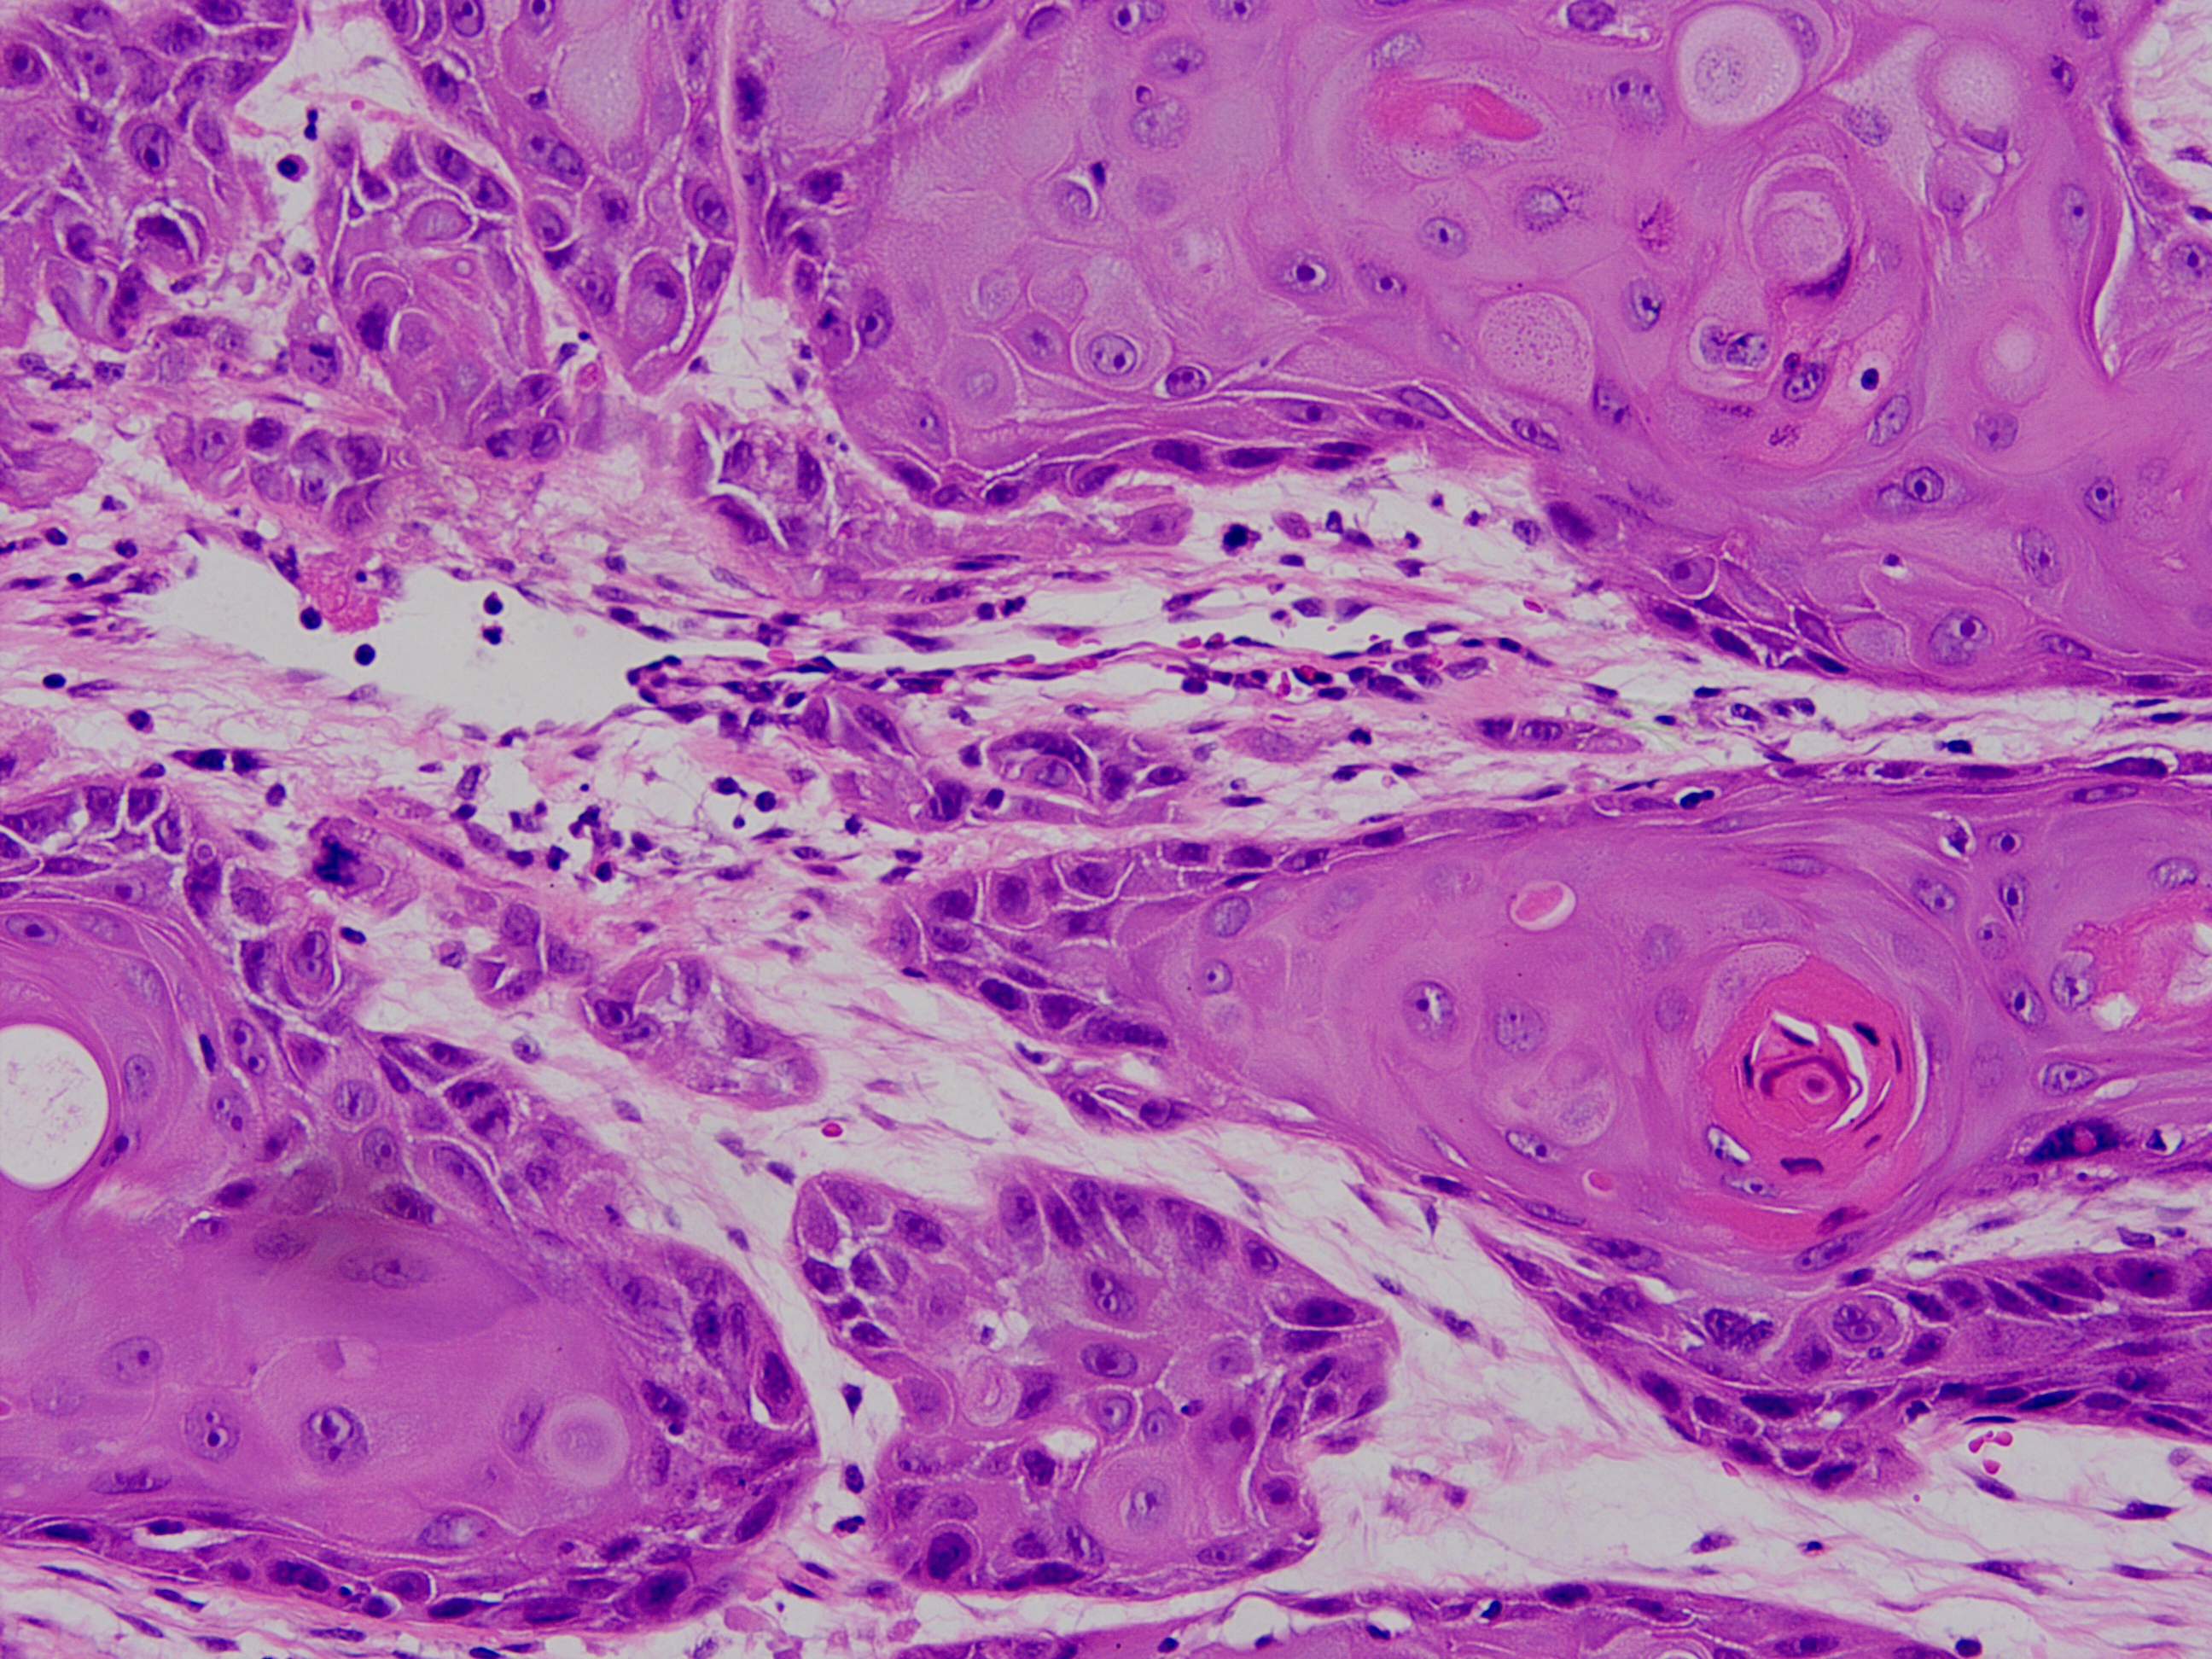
View 1: 20x objective.
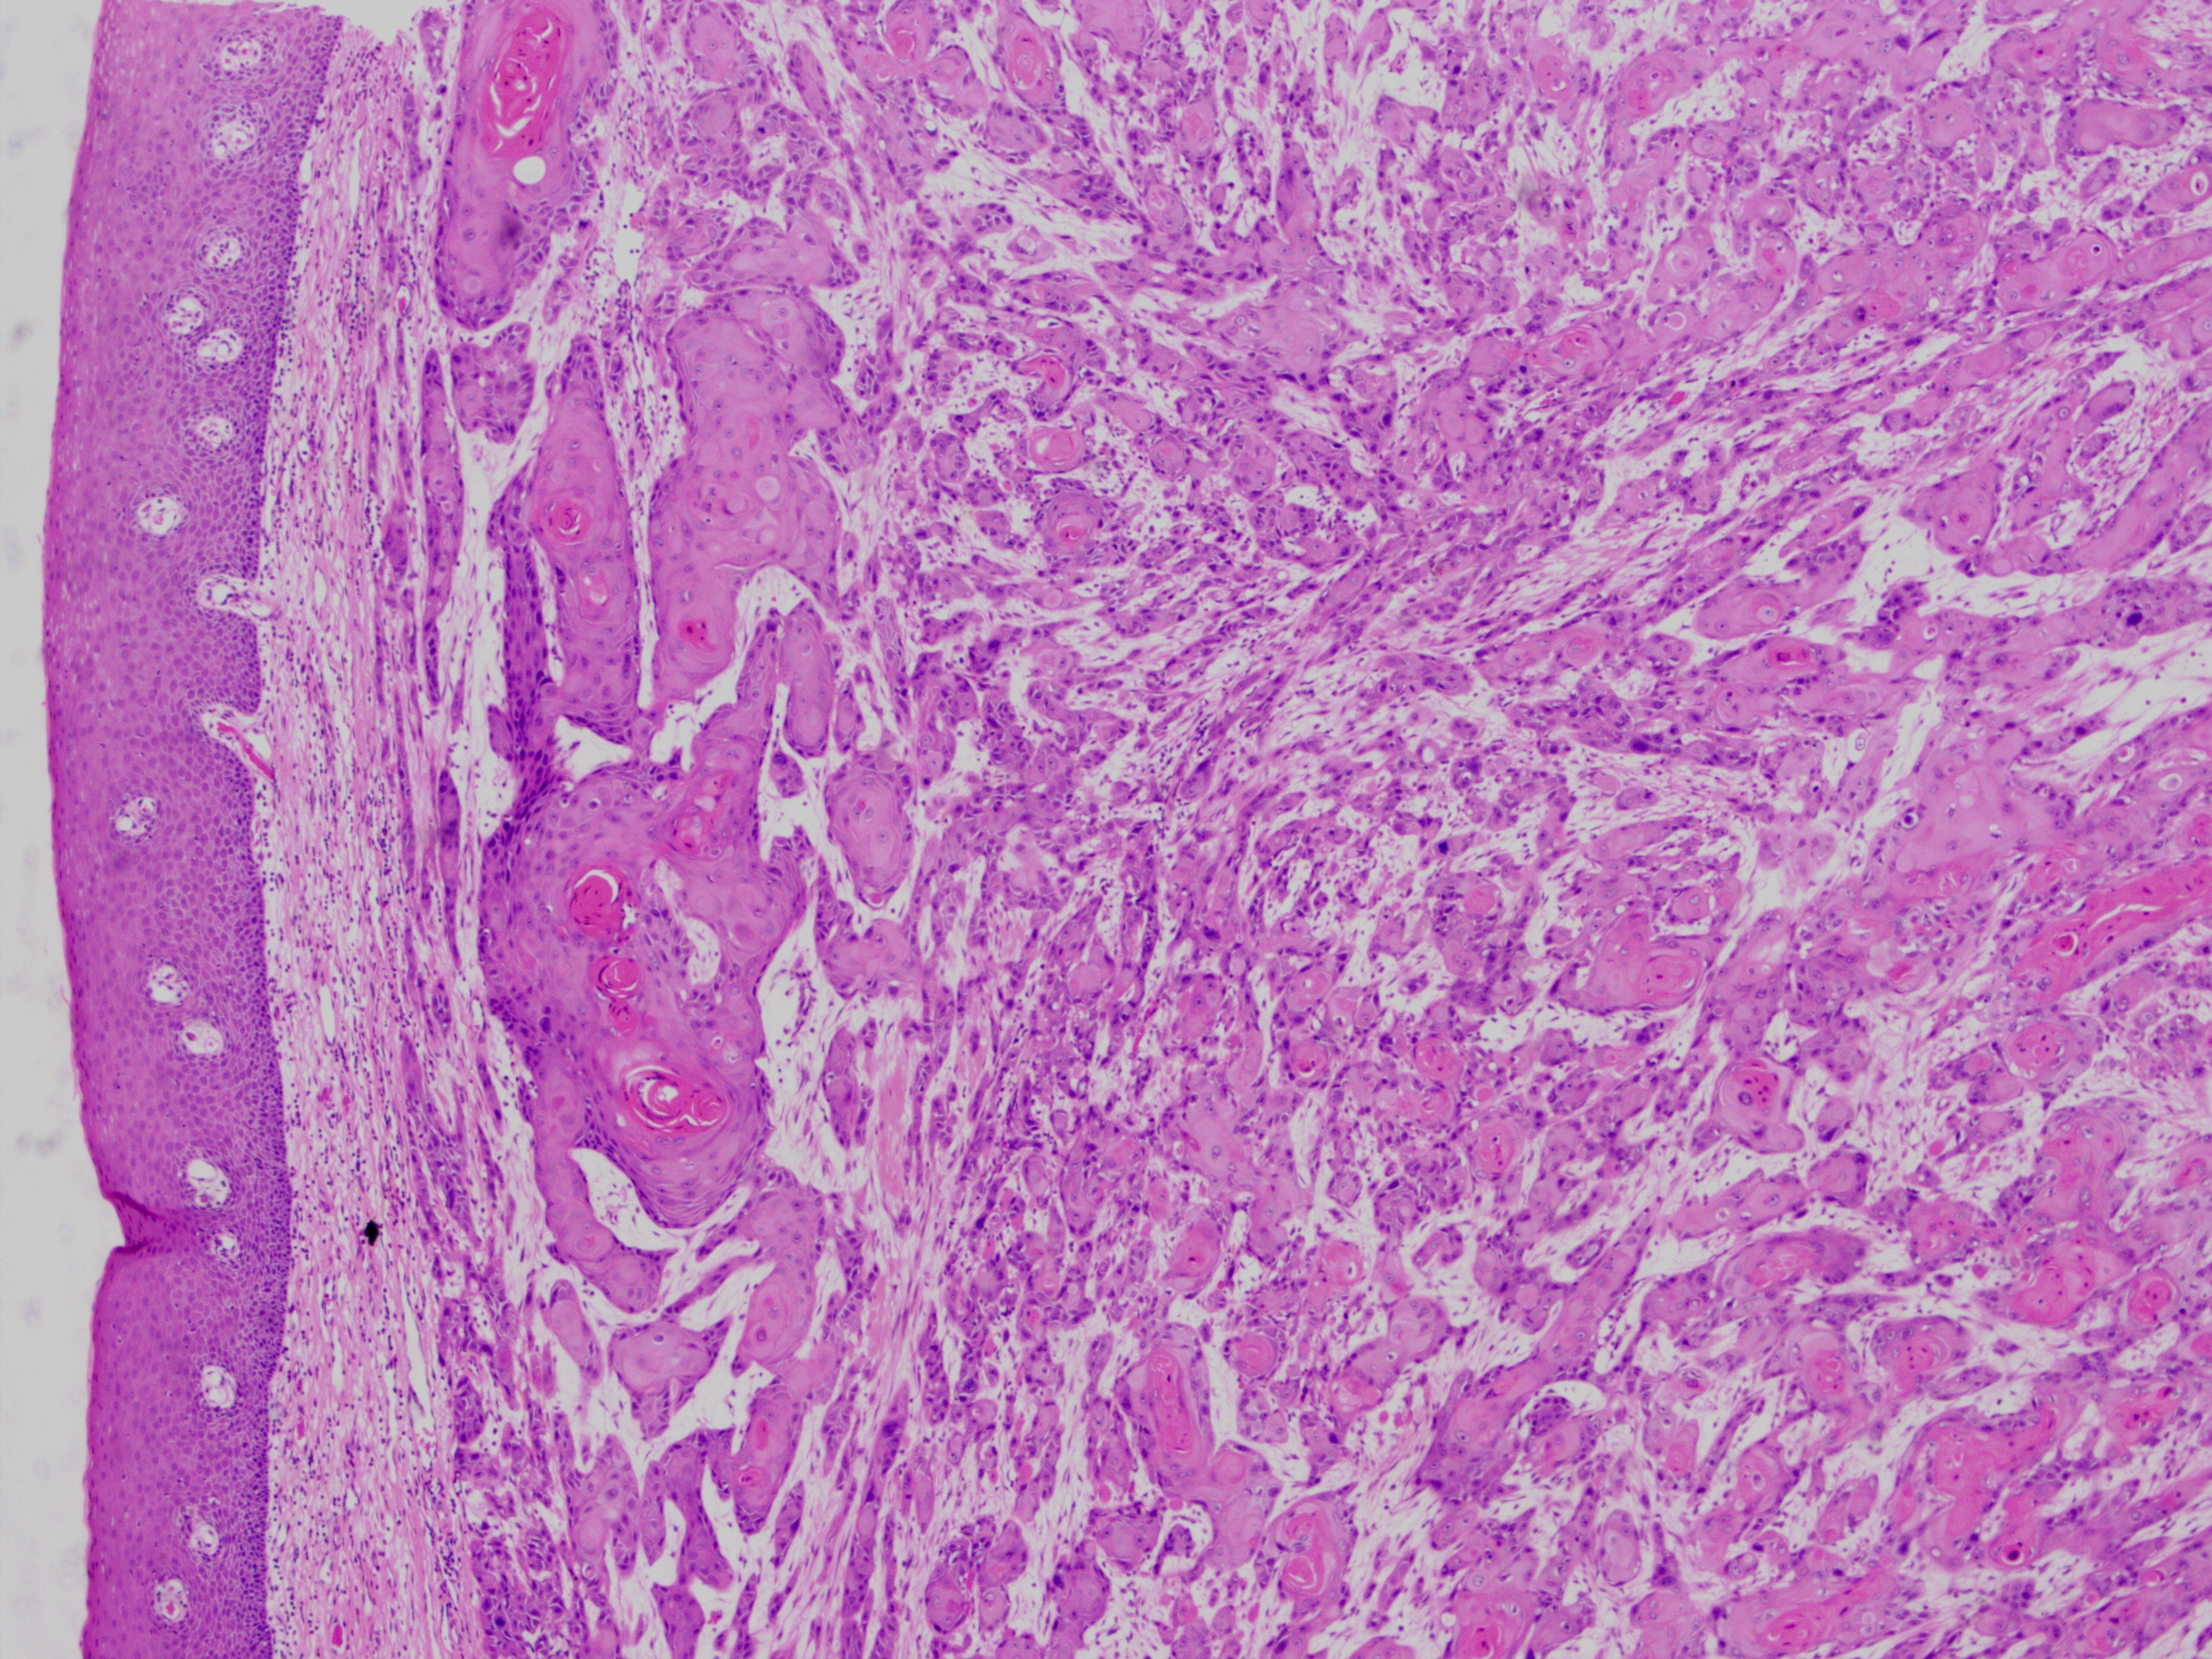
View 2: 4x objective.
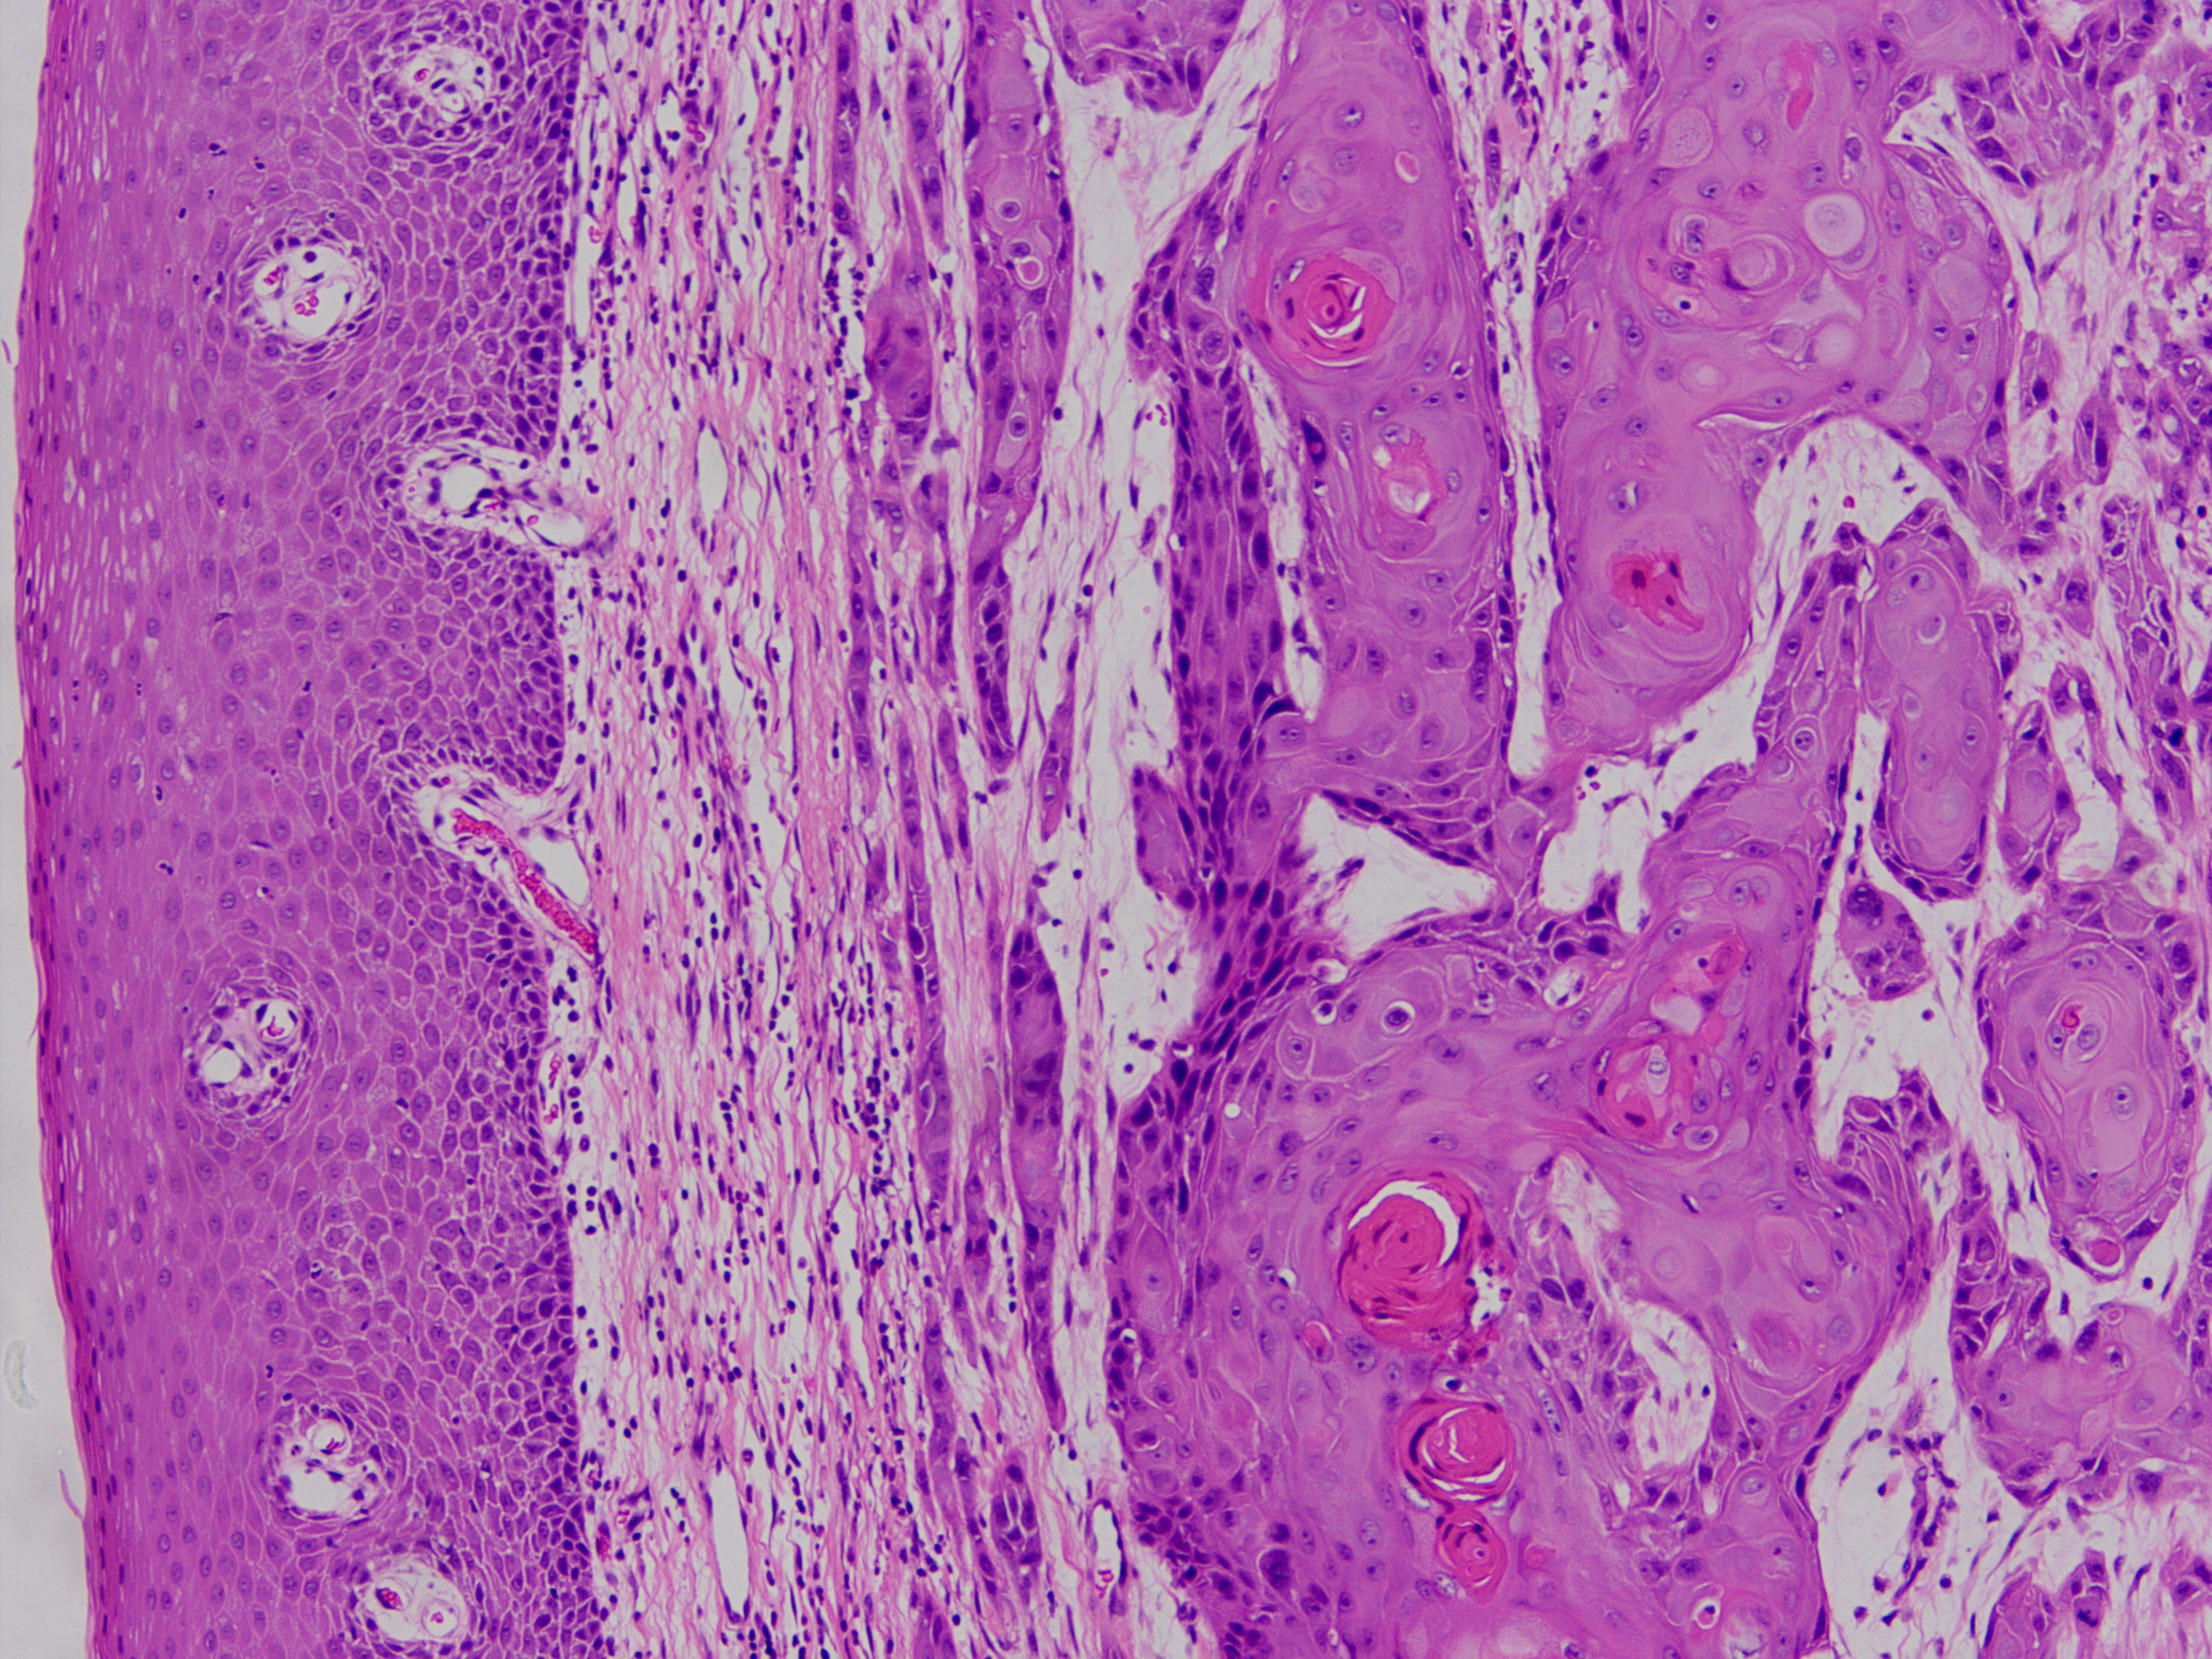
View 3: 10x objective.
Formalin-fixed, paraffin-embedded tissue from the tongue, stained with H&E; three views of one area from the tumor.
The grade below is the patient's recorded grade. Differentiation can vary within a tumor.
The tumor was diagnosed as moderately differentiated oral squamous cell carcinoma.